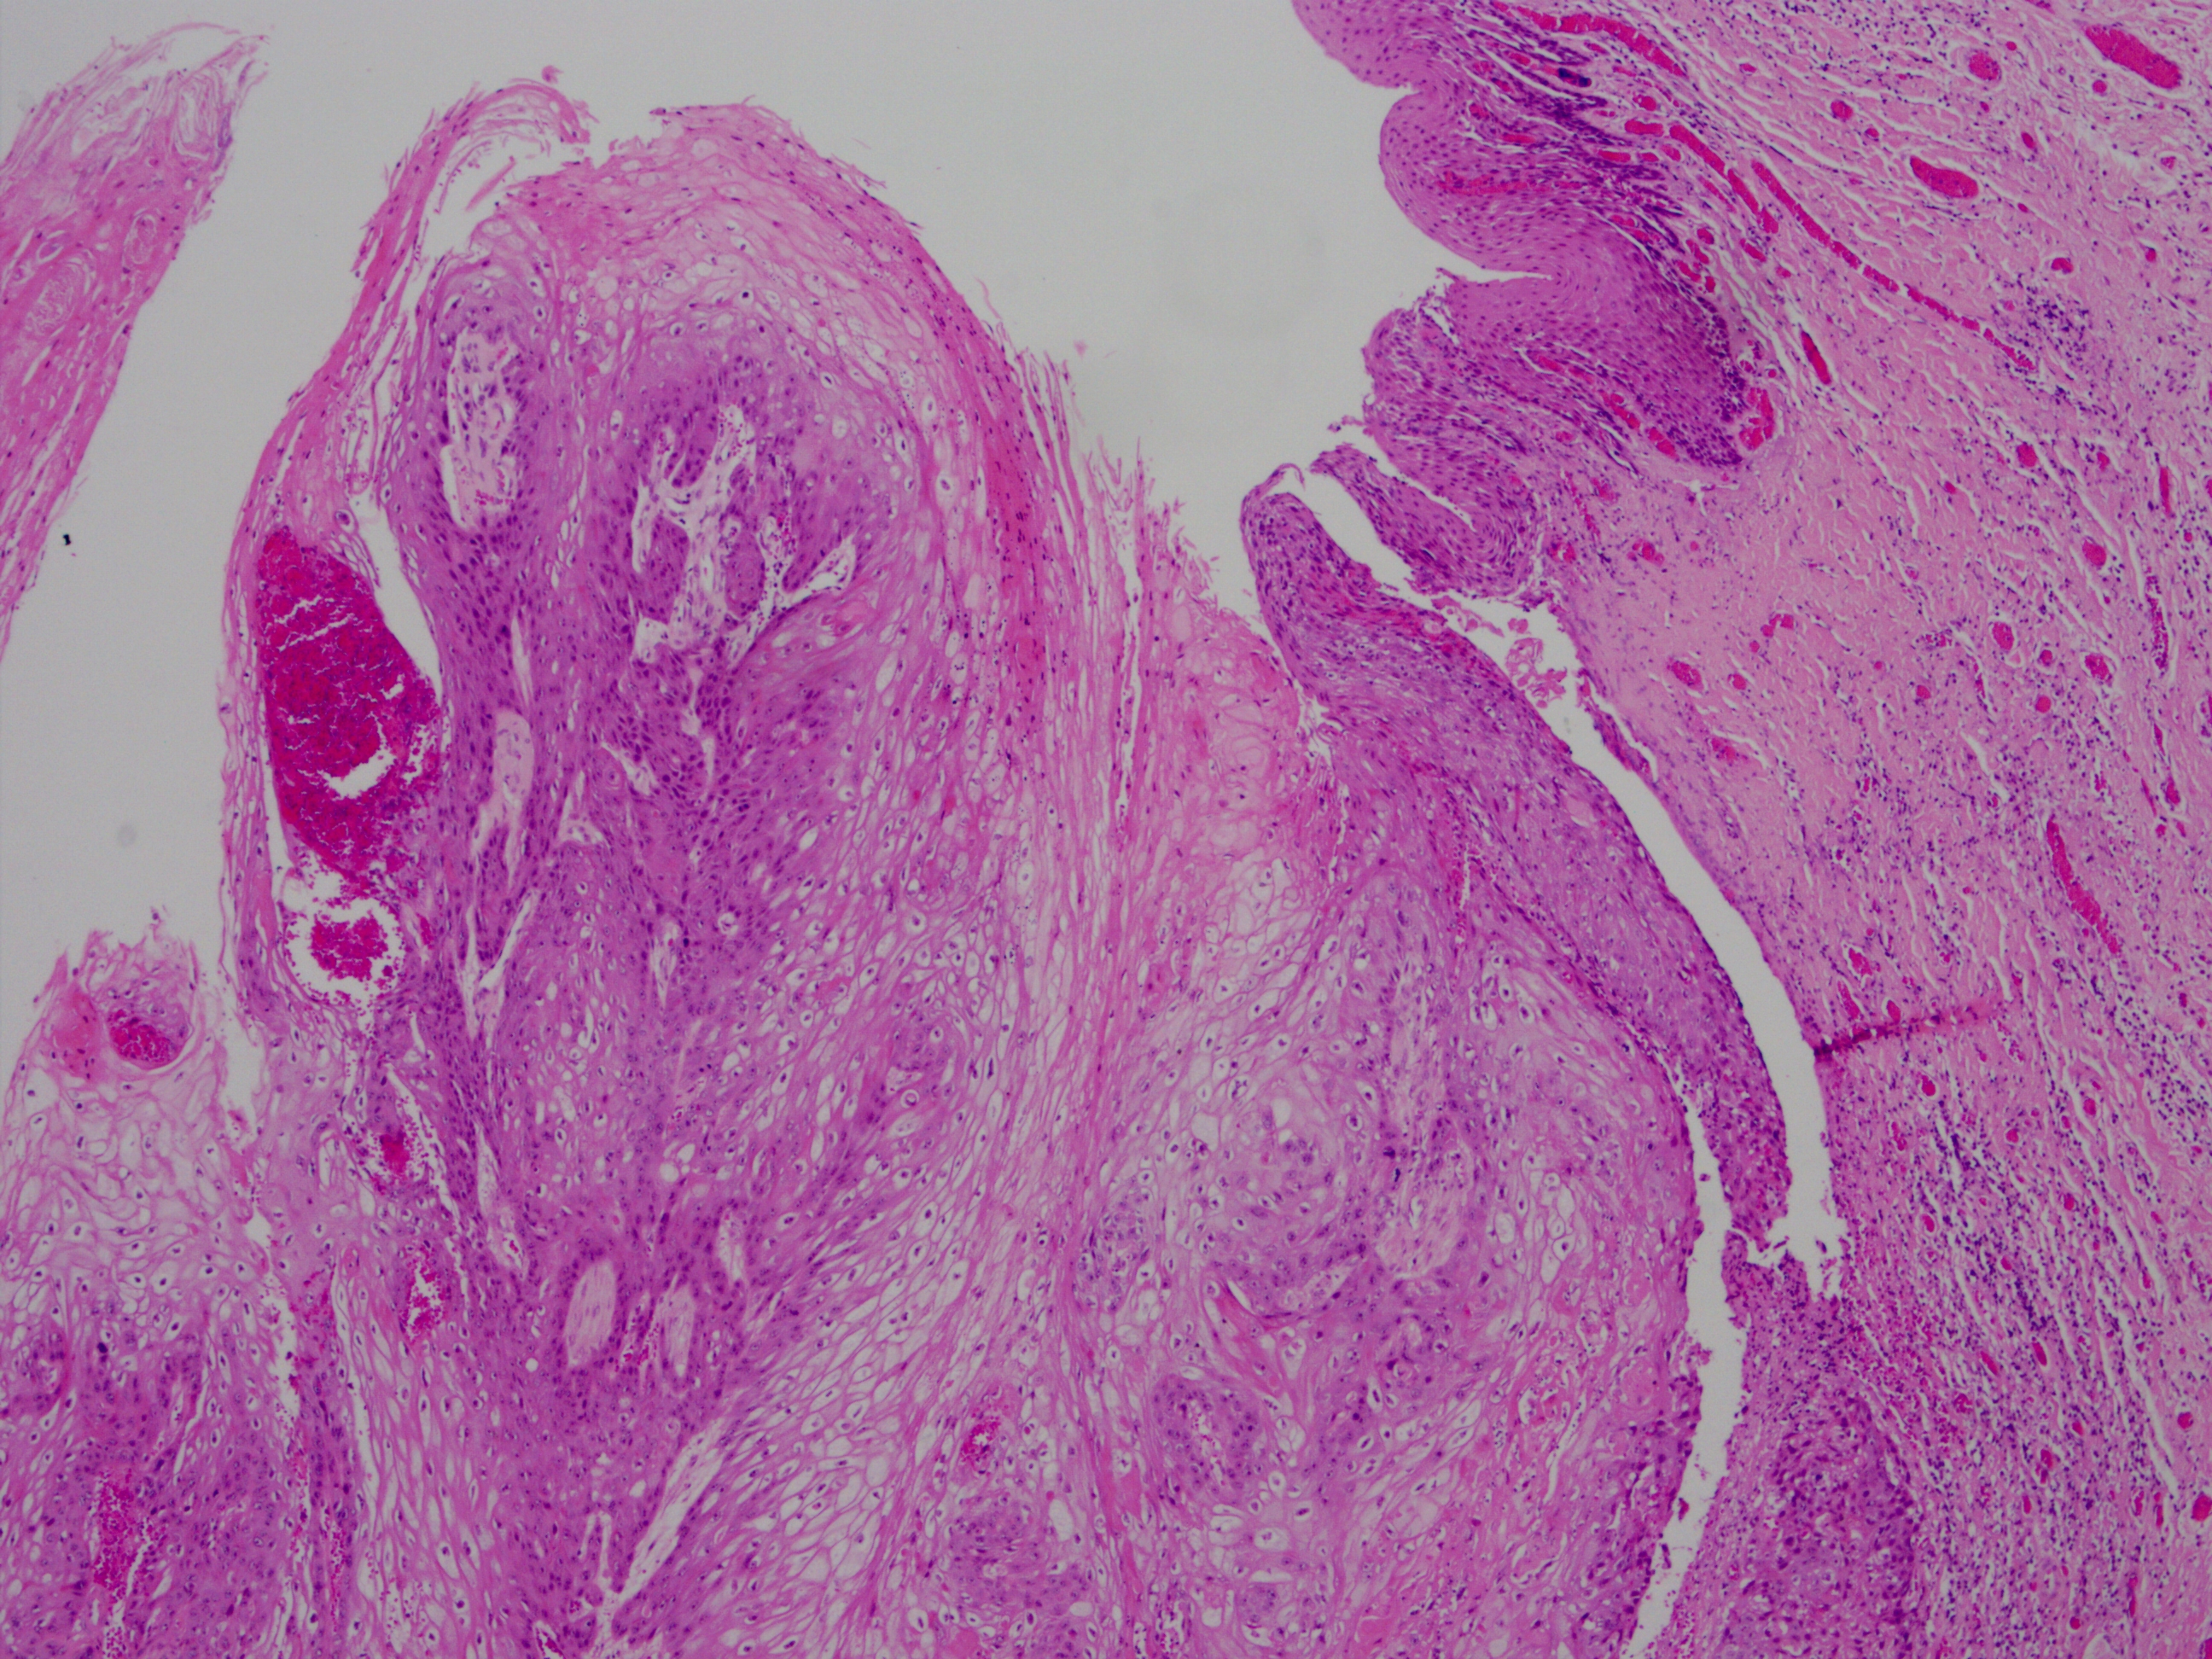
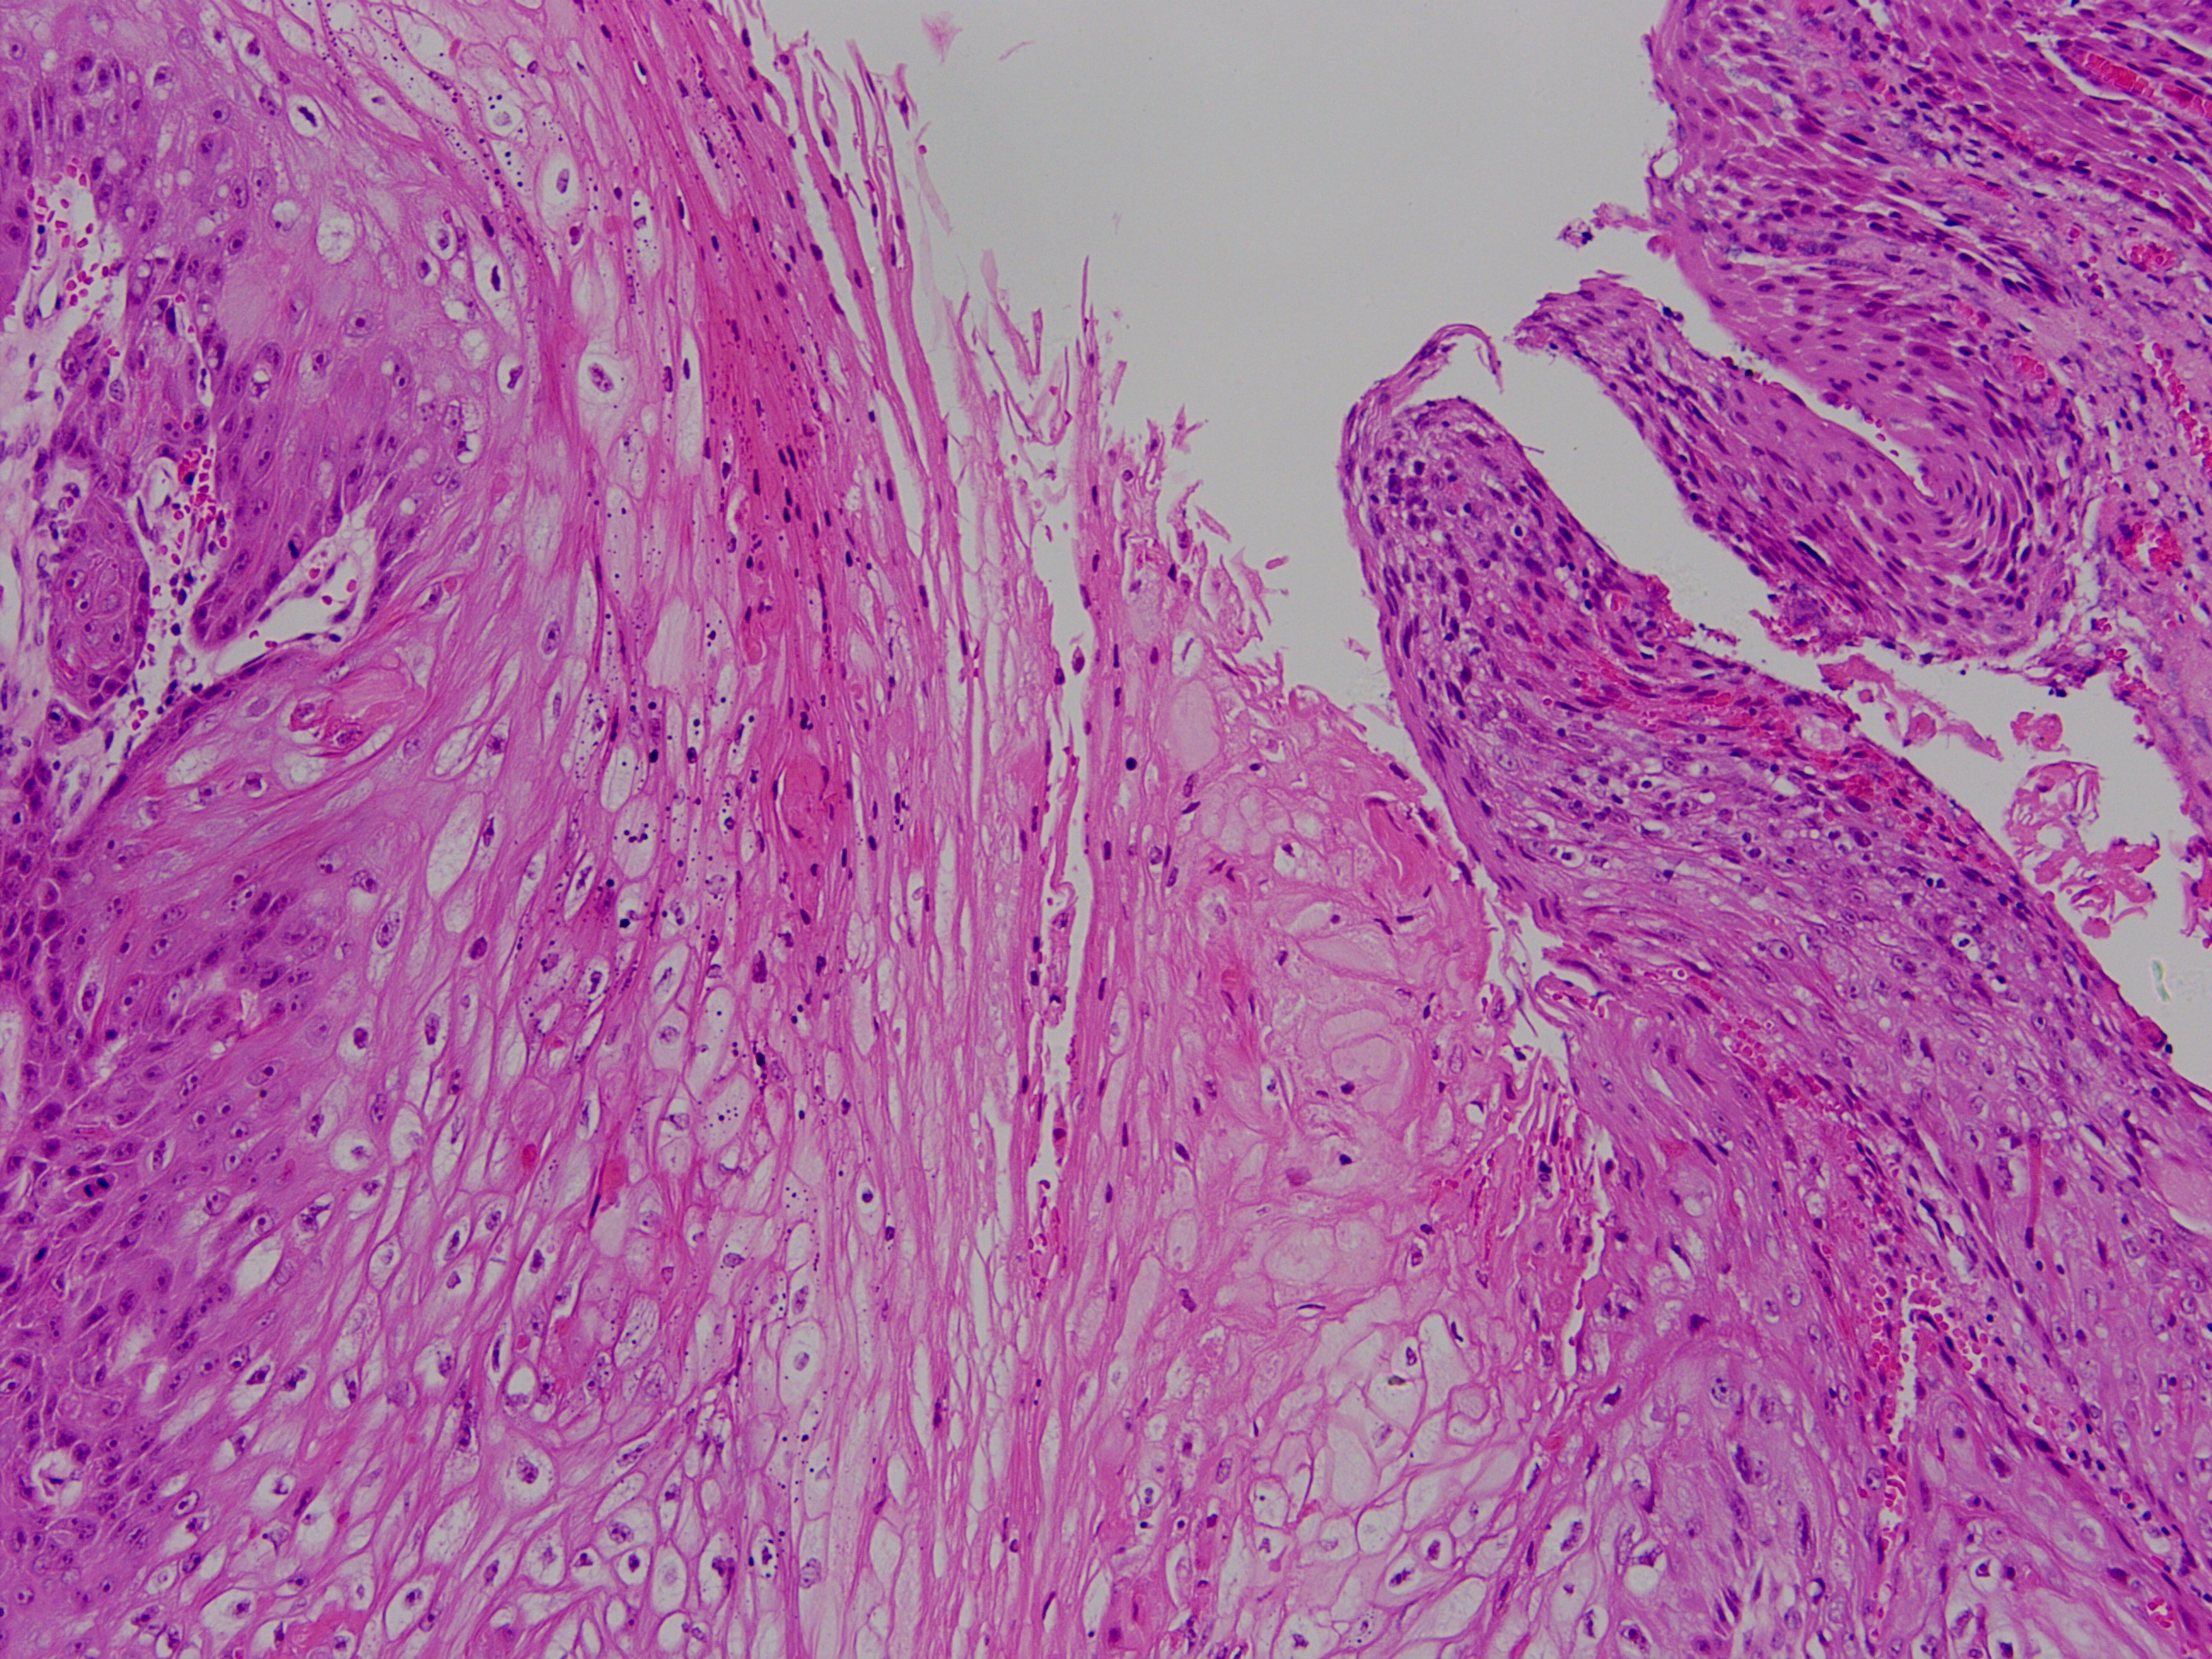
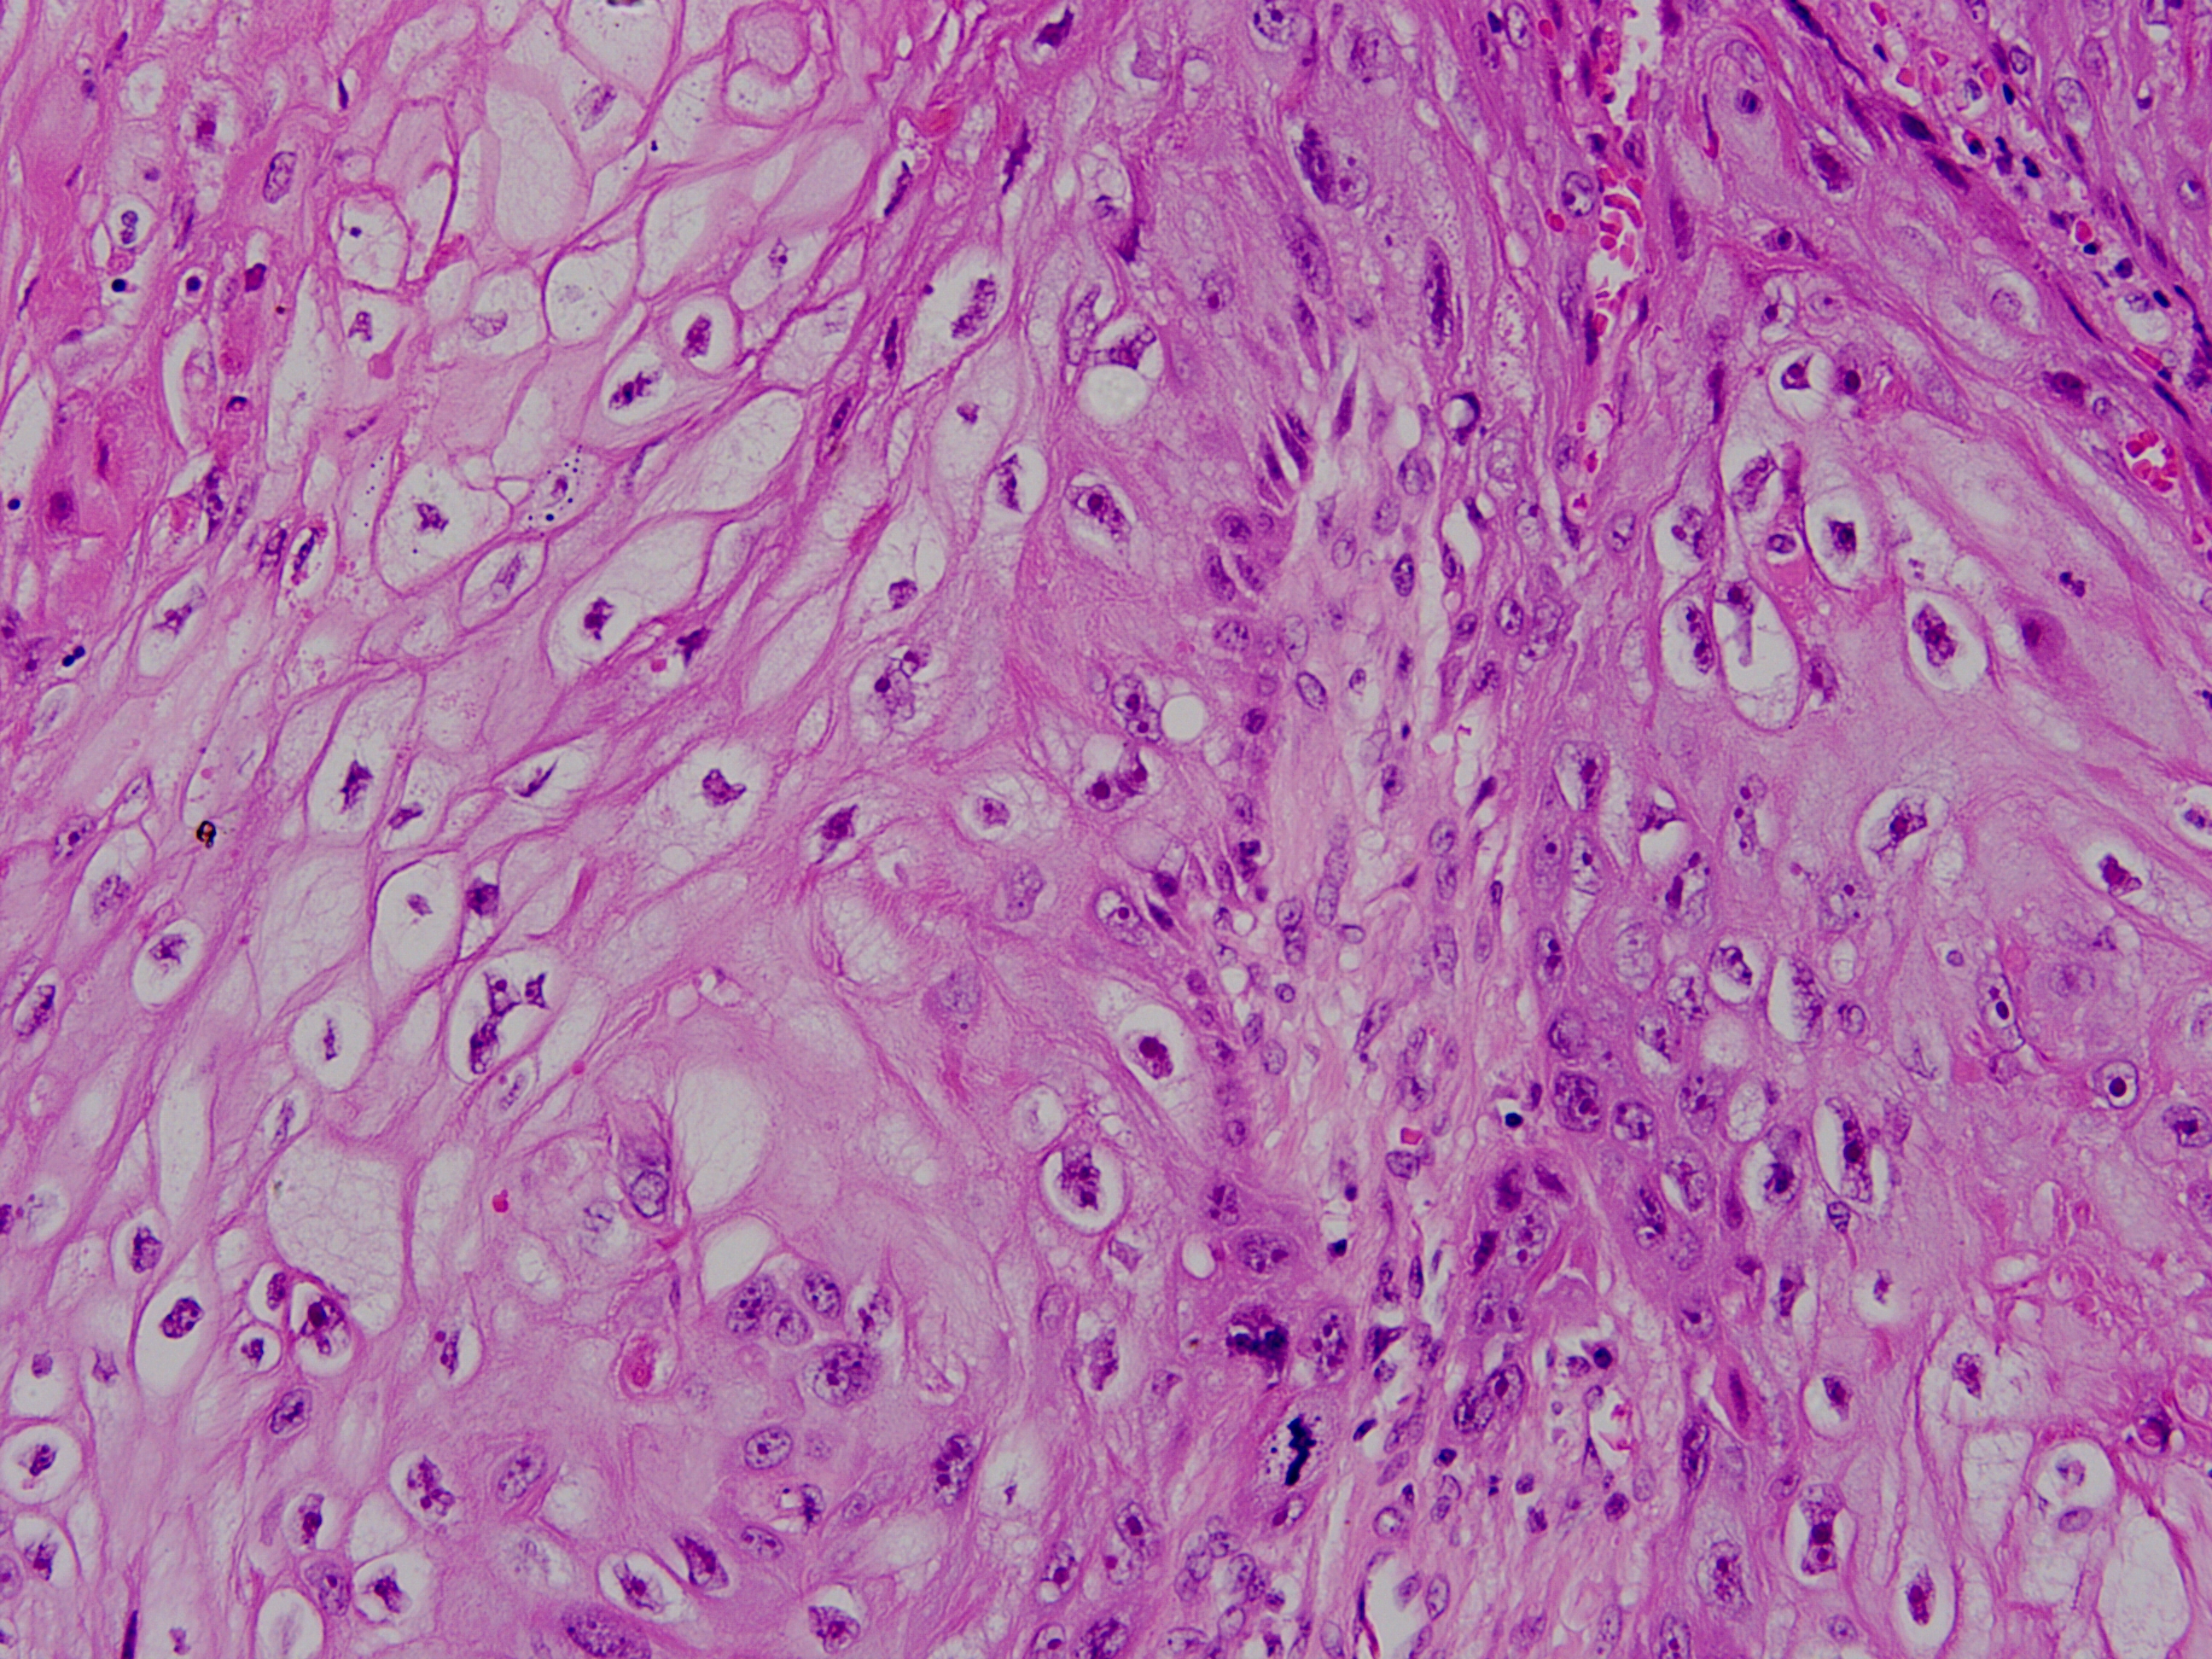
Formalin-fixed, paraffin-embedded tissue from the gingiva or jaw, stained with H&E; three views of one area from the tumor at ×40, ×100 and ×200, in that order.
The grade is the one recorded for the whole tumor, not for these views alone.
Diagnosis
Moderately differentiated oral squamous cell carcinoma.